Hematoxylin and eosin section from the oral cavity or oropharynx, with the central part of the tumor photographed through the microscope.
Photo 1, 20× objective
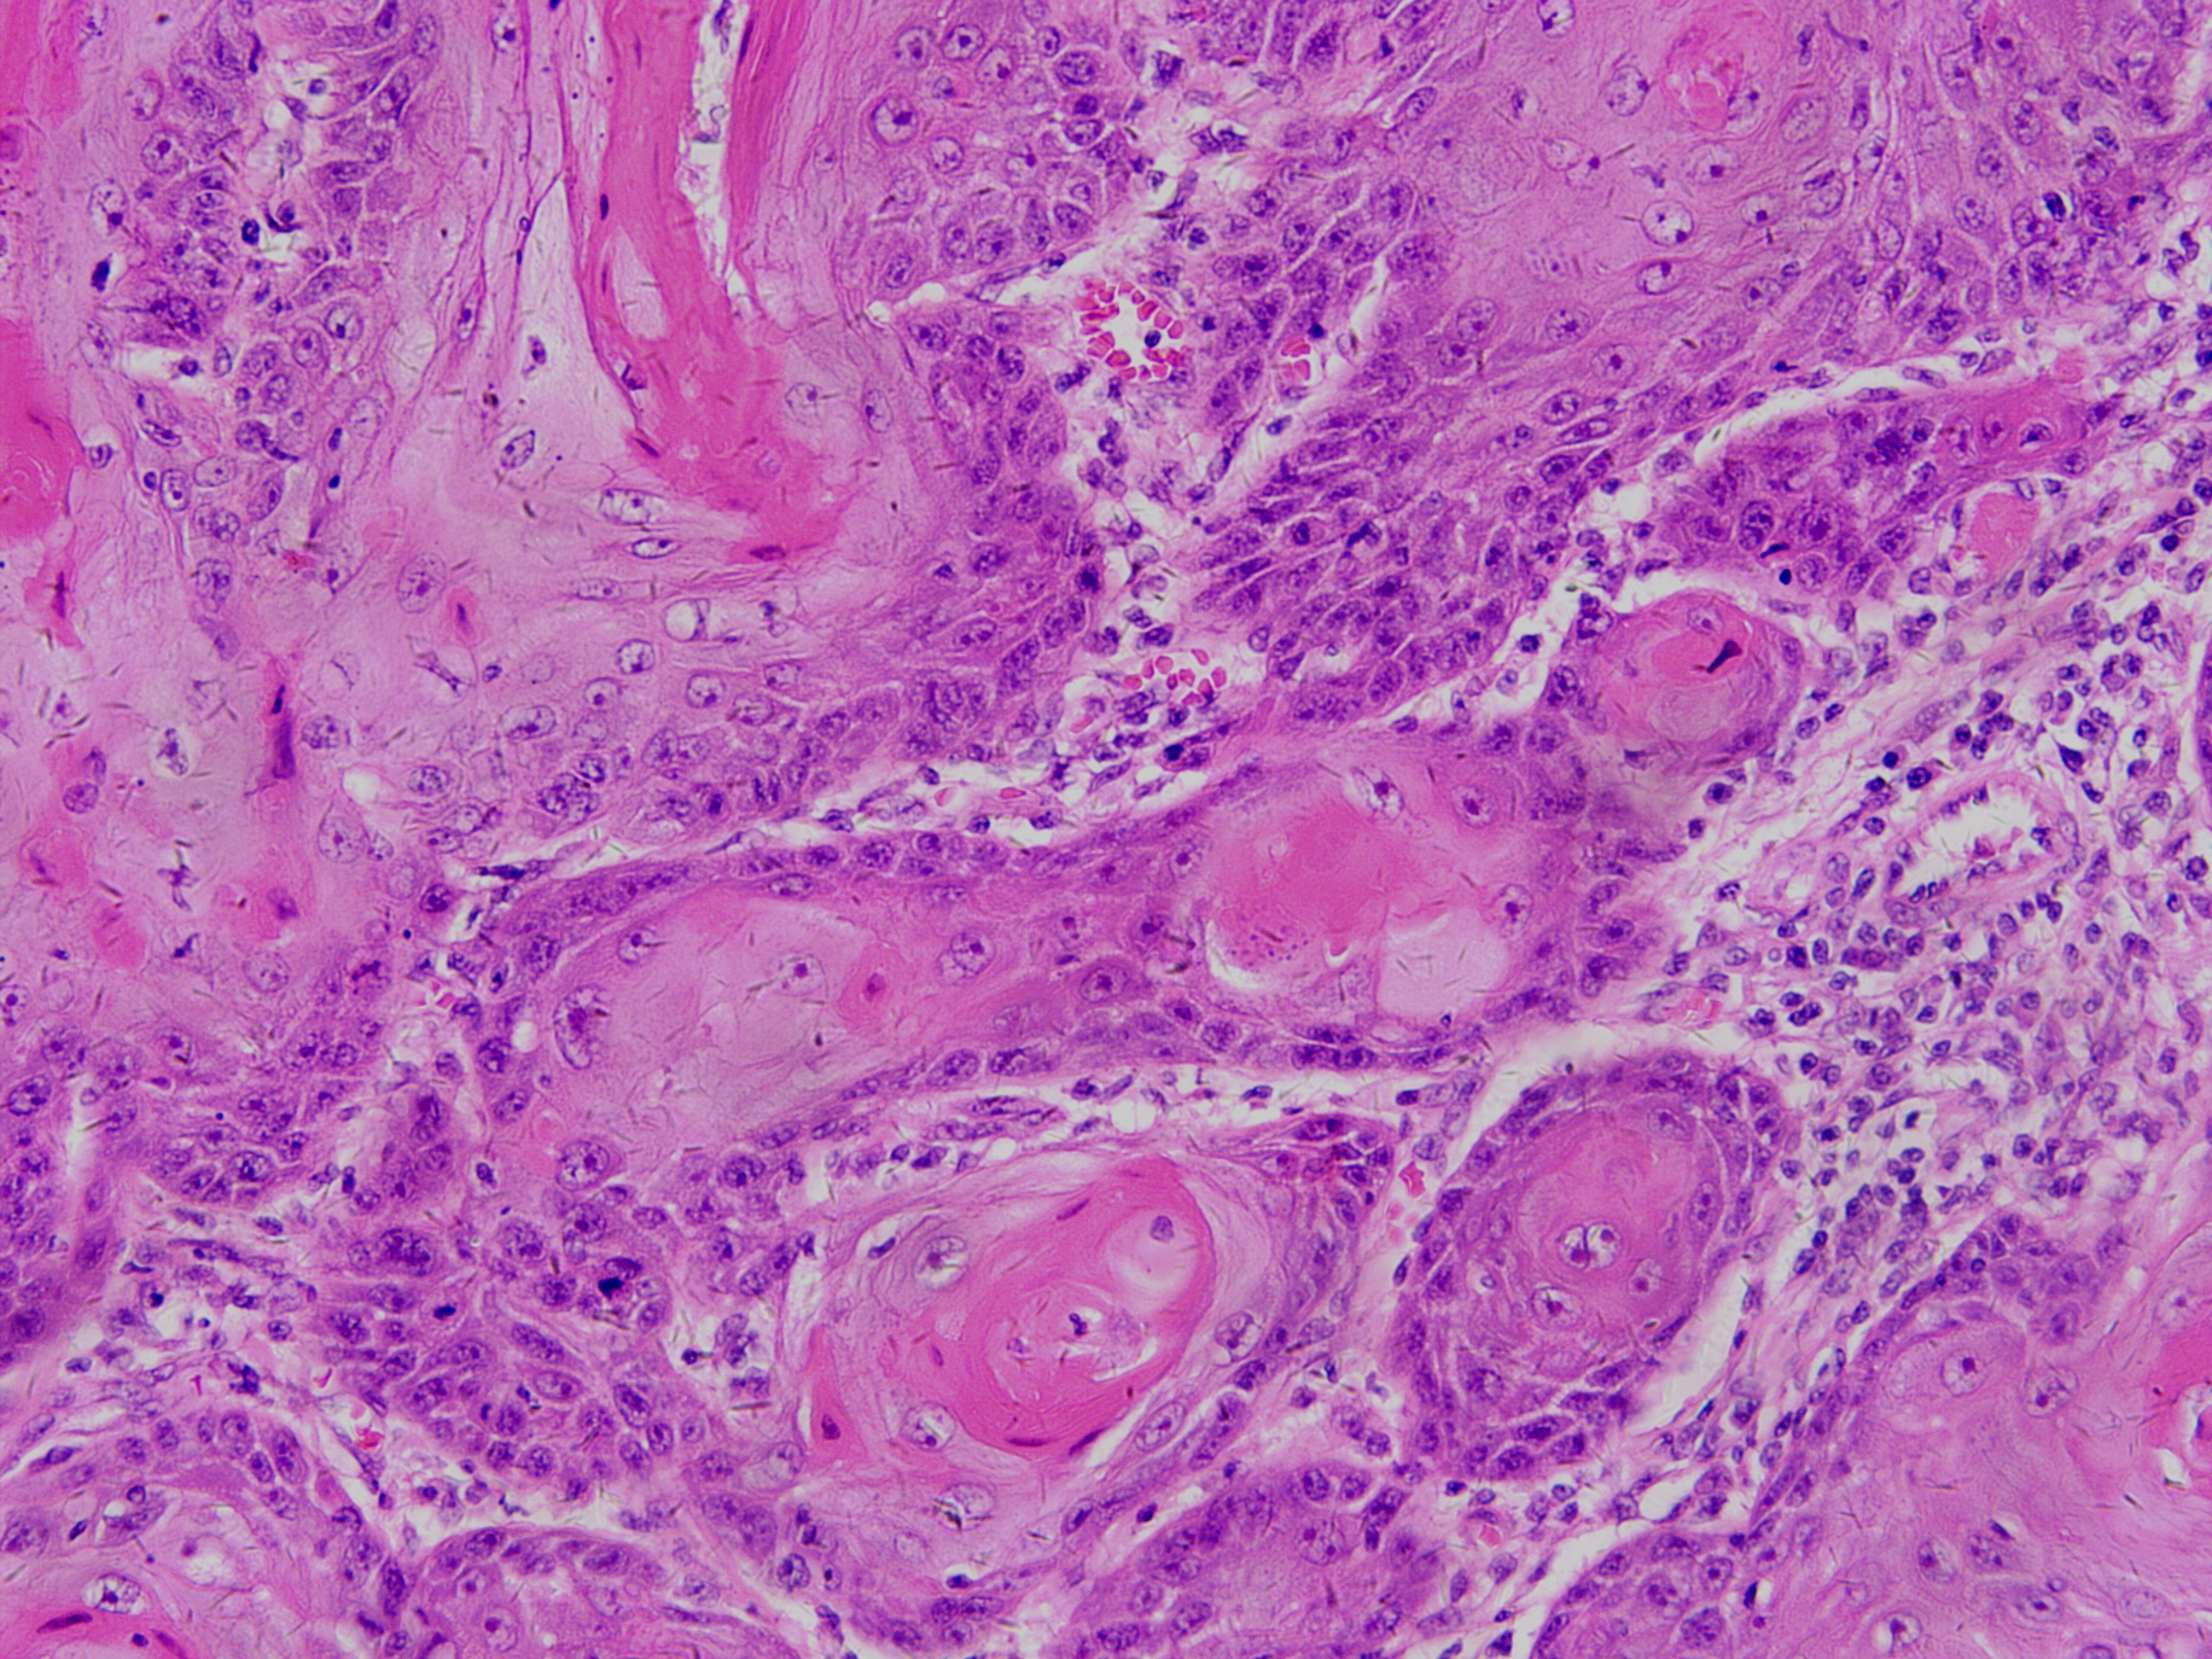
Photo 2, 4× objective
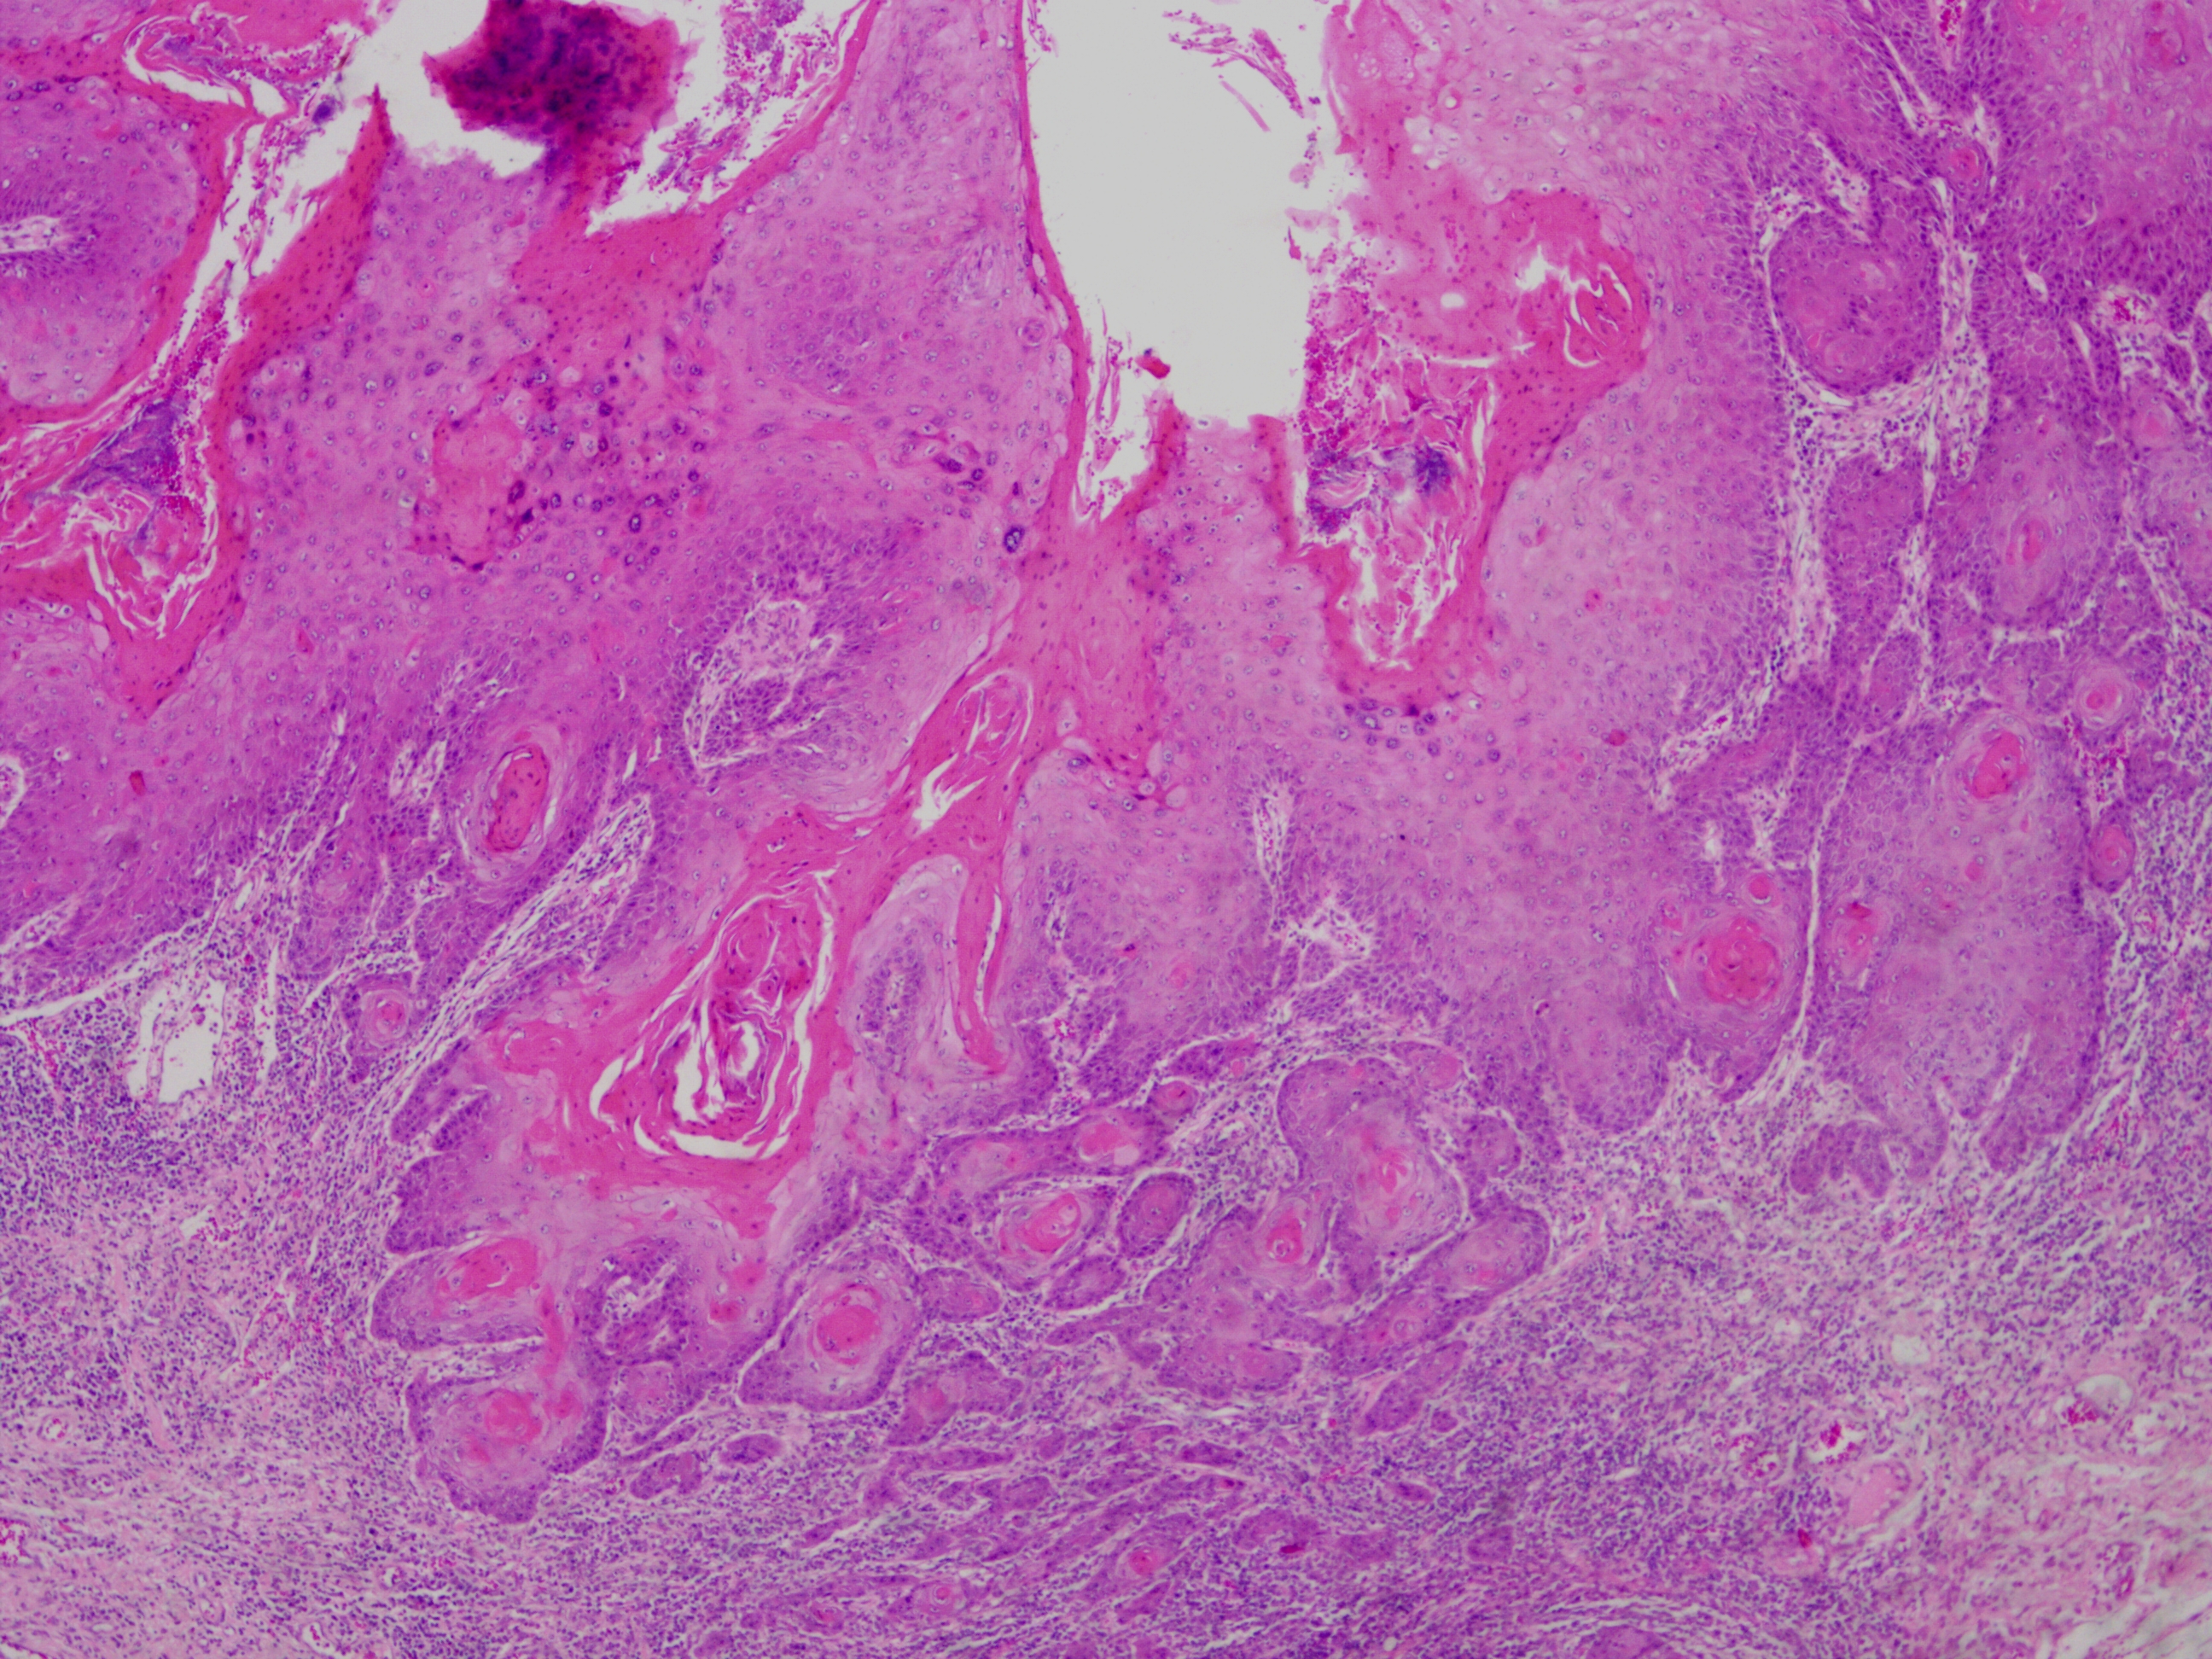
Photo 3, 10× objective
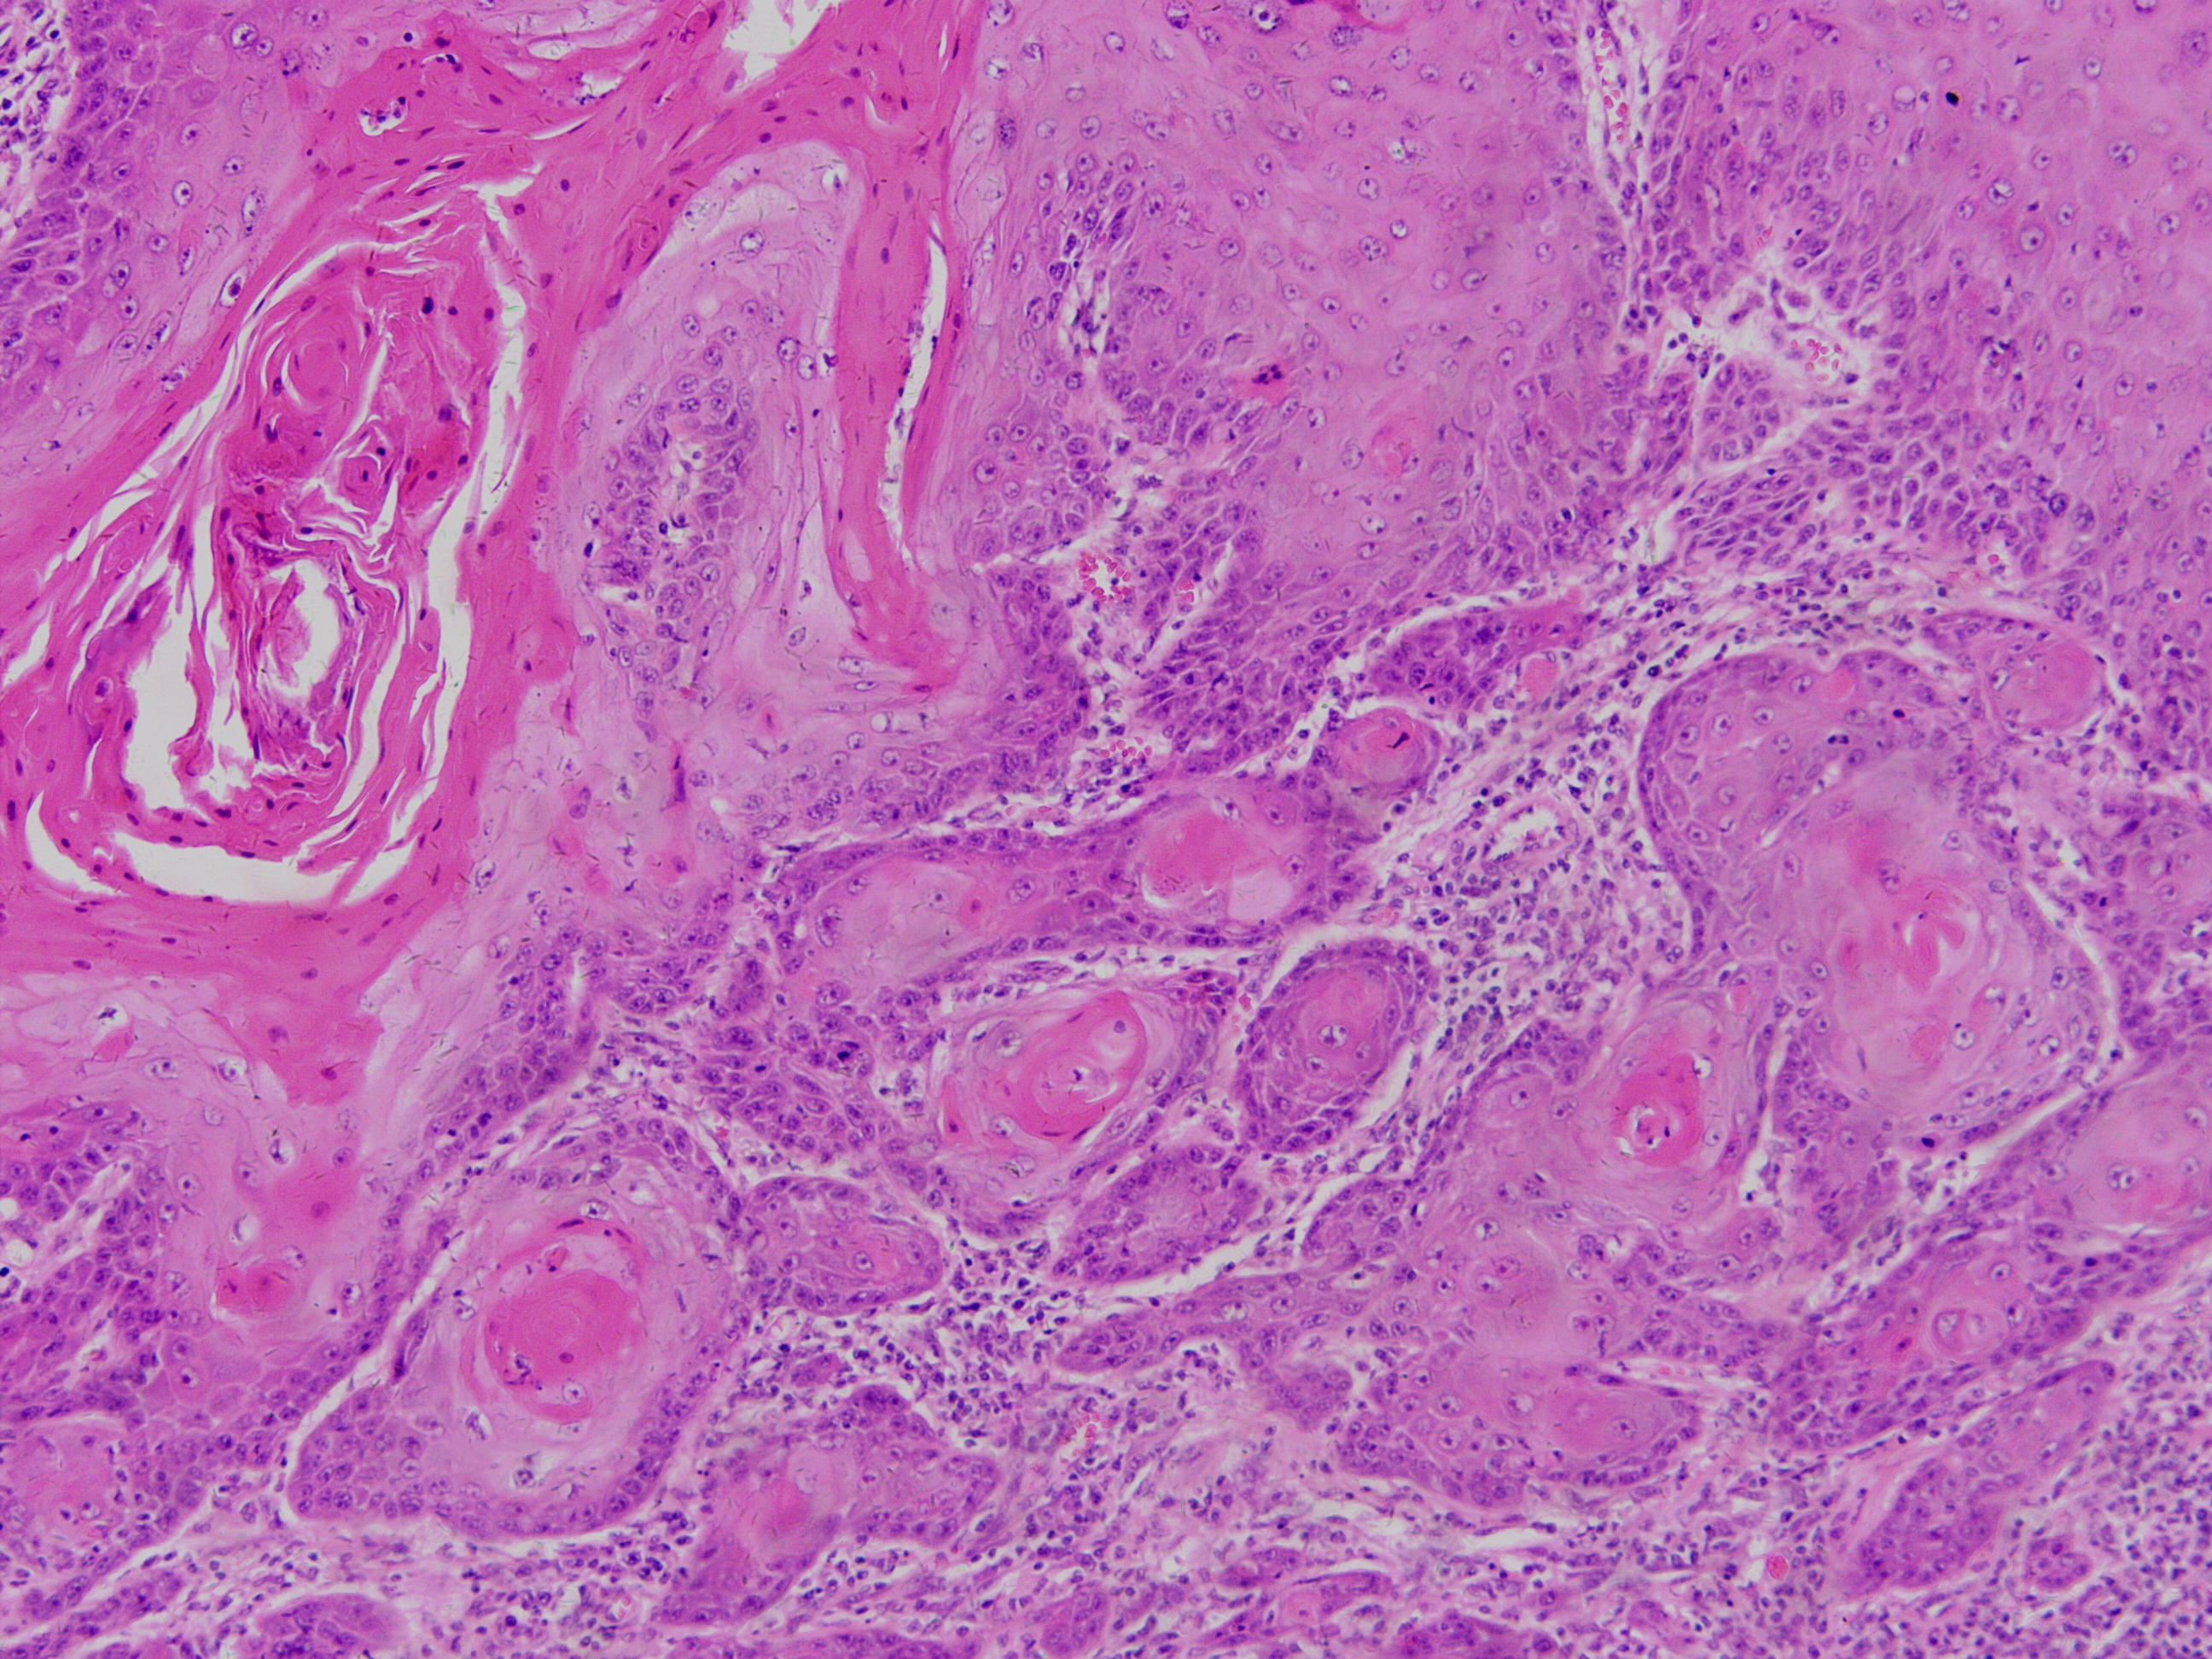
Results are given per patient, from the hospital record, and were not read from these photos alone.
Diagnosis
Squamous cell carcinoma, well differentiated.
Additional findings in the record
No evidence of perineural invasion (PNI) or vascular invasion is recorded. The record gives the resection margin as clear of tumor.